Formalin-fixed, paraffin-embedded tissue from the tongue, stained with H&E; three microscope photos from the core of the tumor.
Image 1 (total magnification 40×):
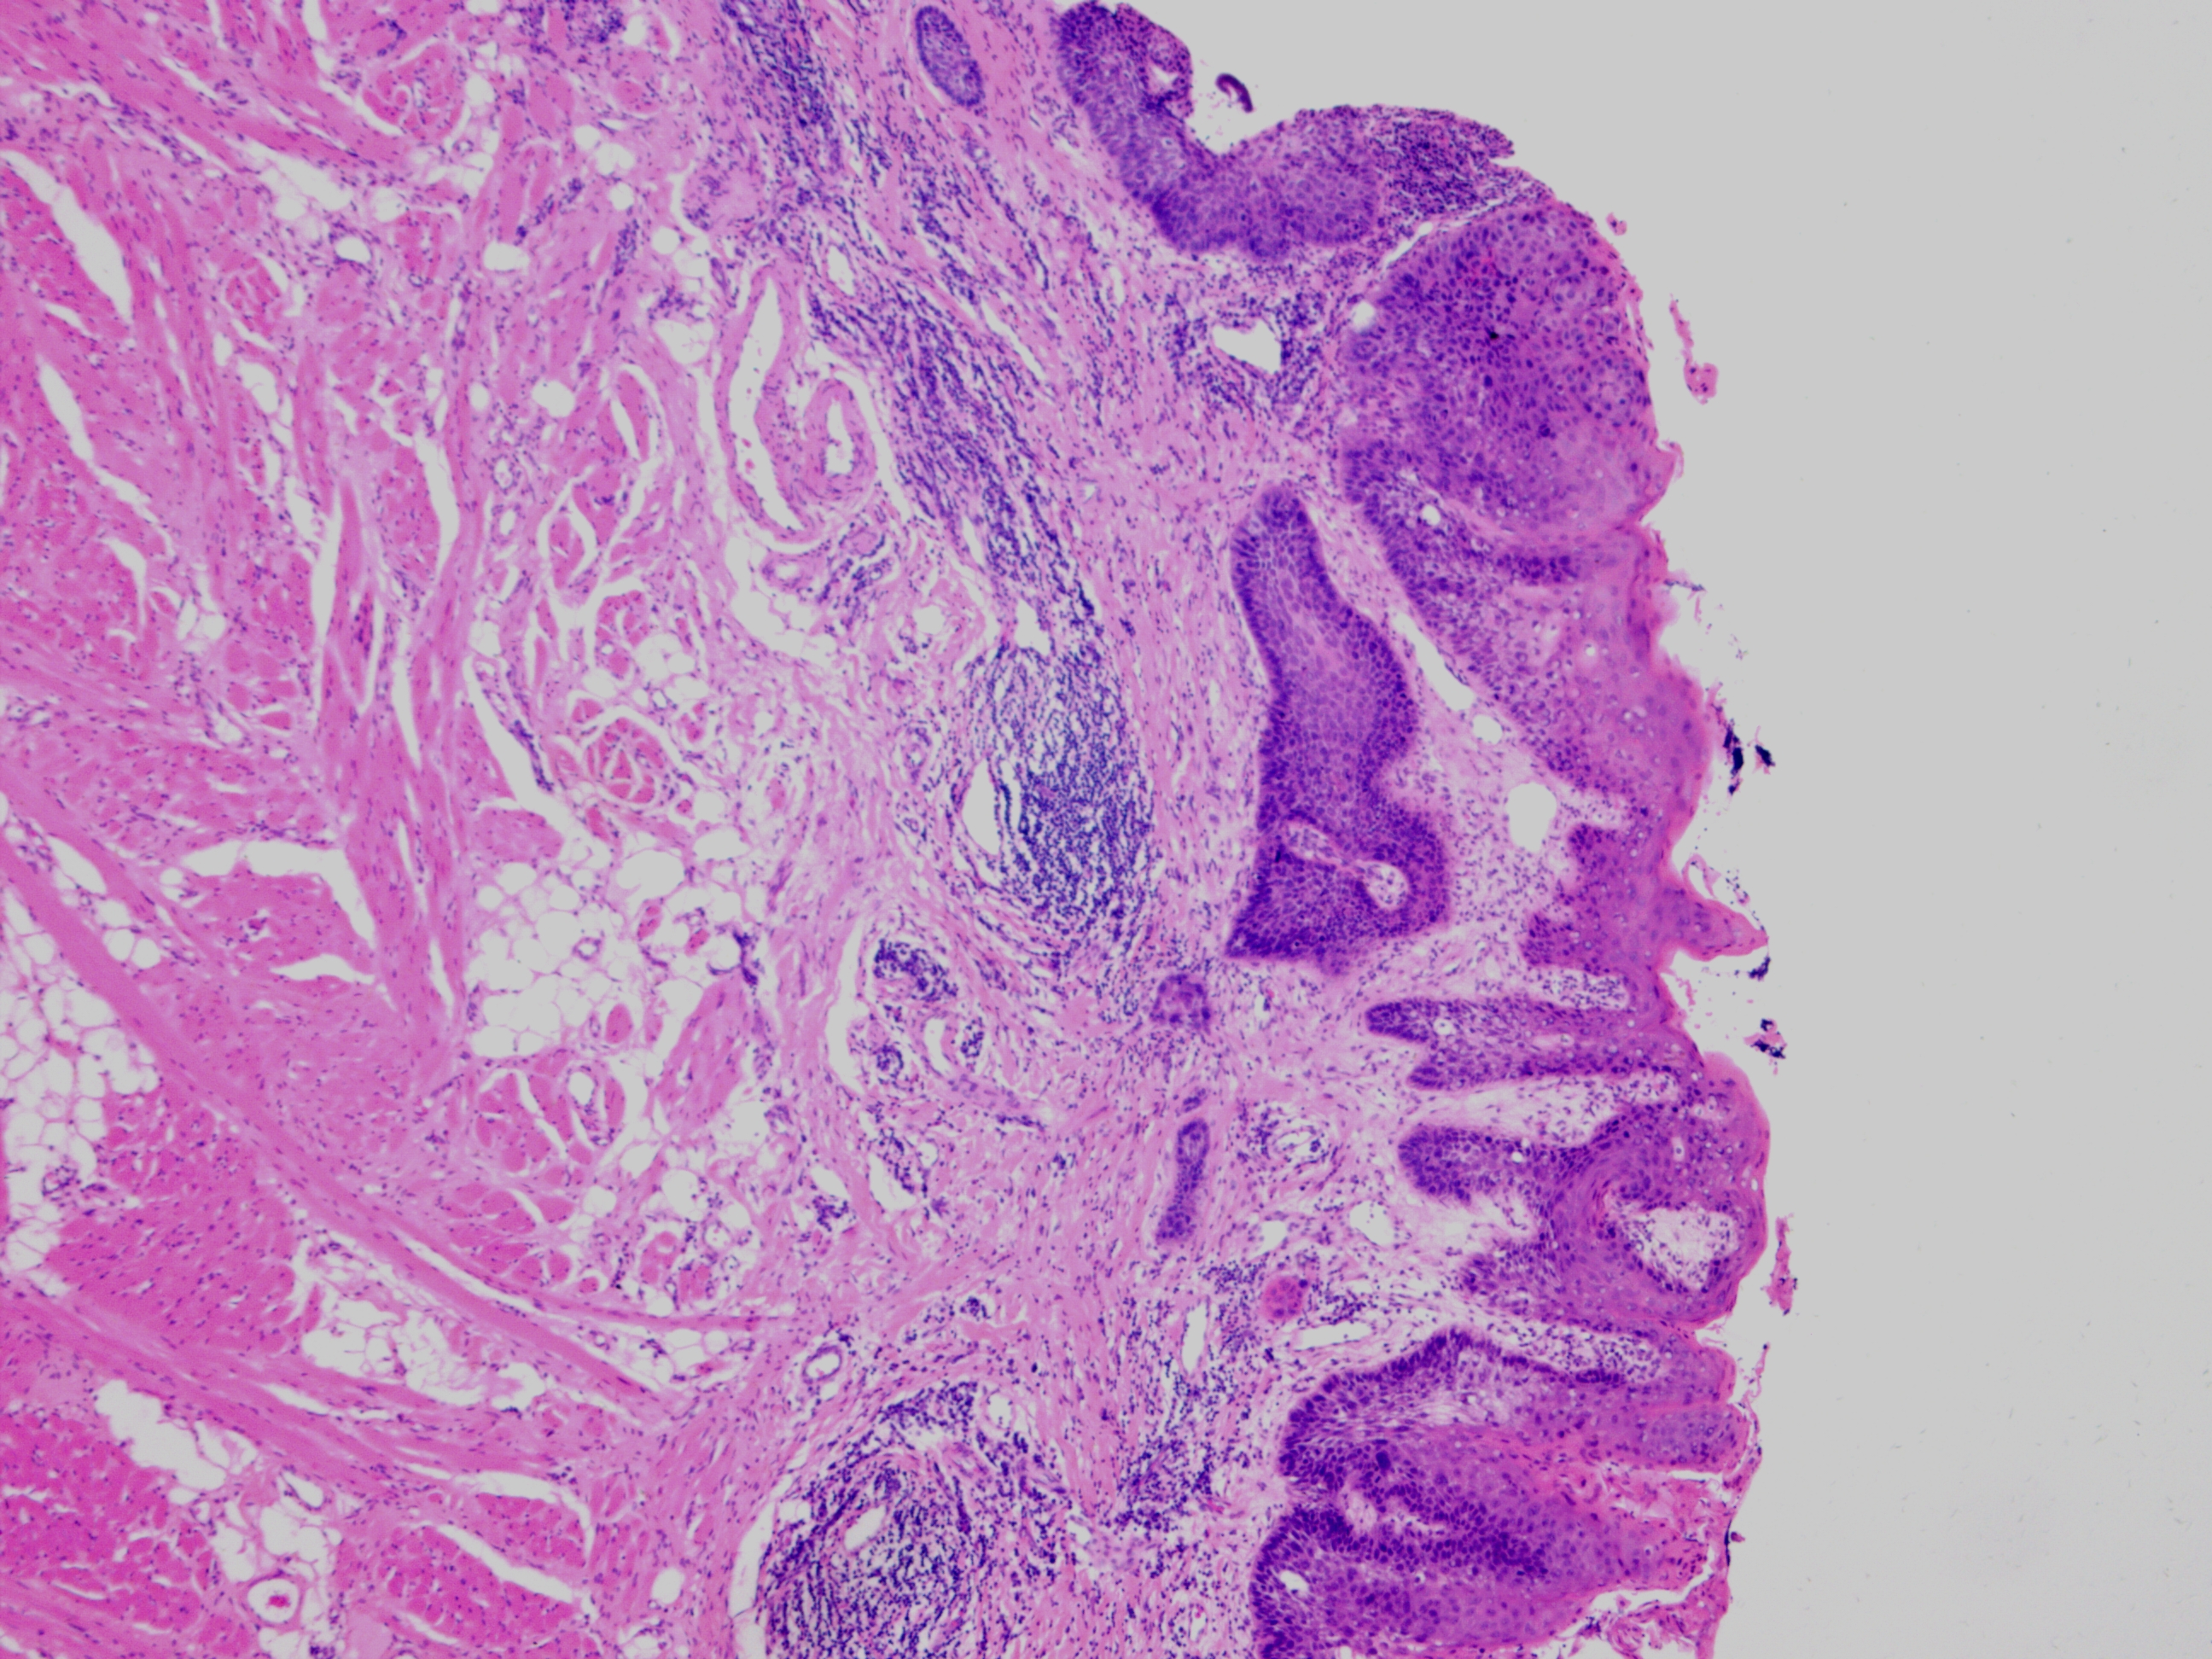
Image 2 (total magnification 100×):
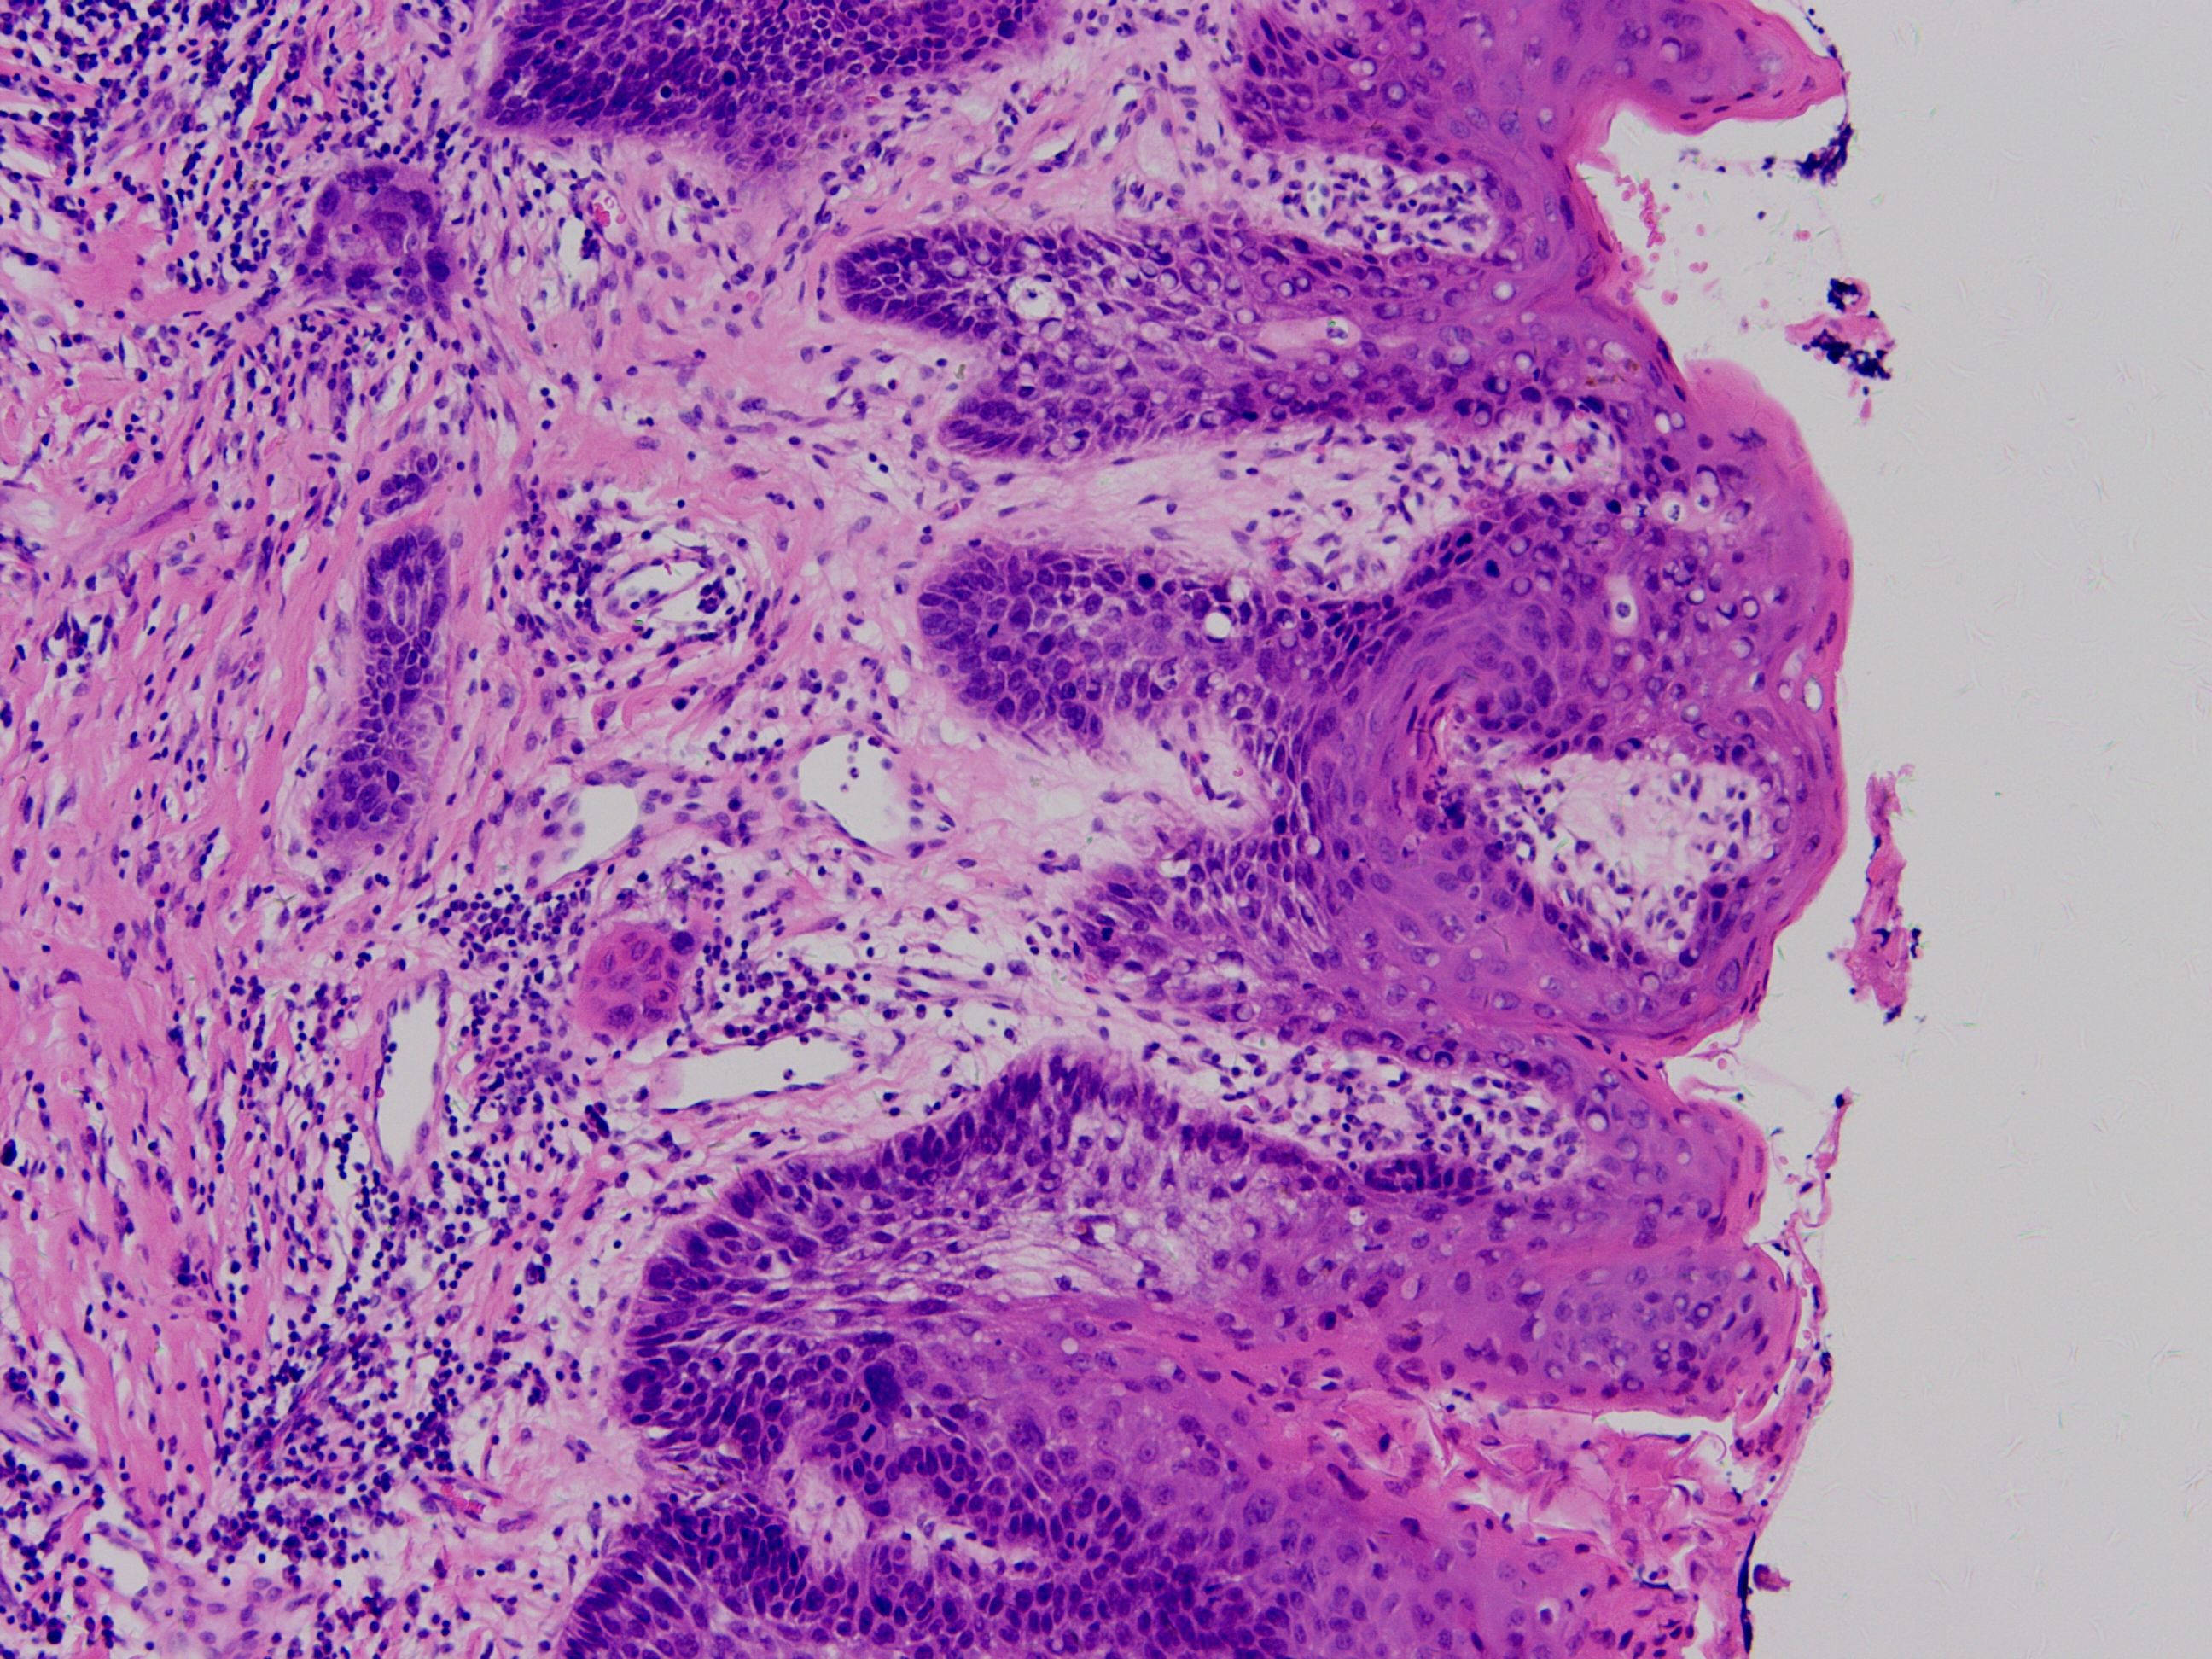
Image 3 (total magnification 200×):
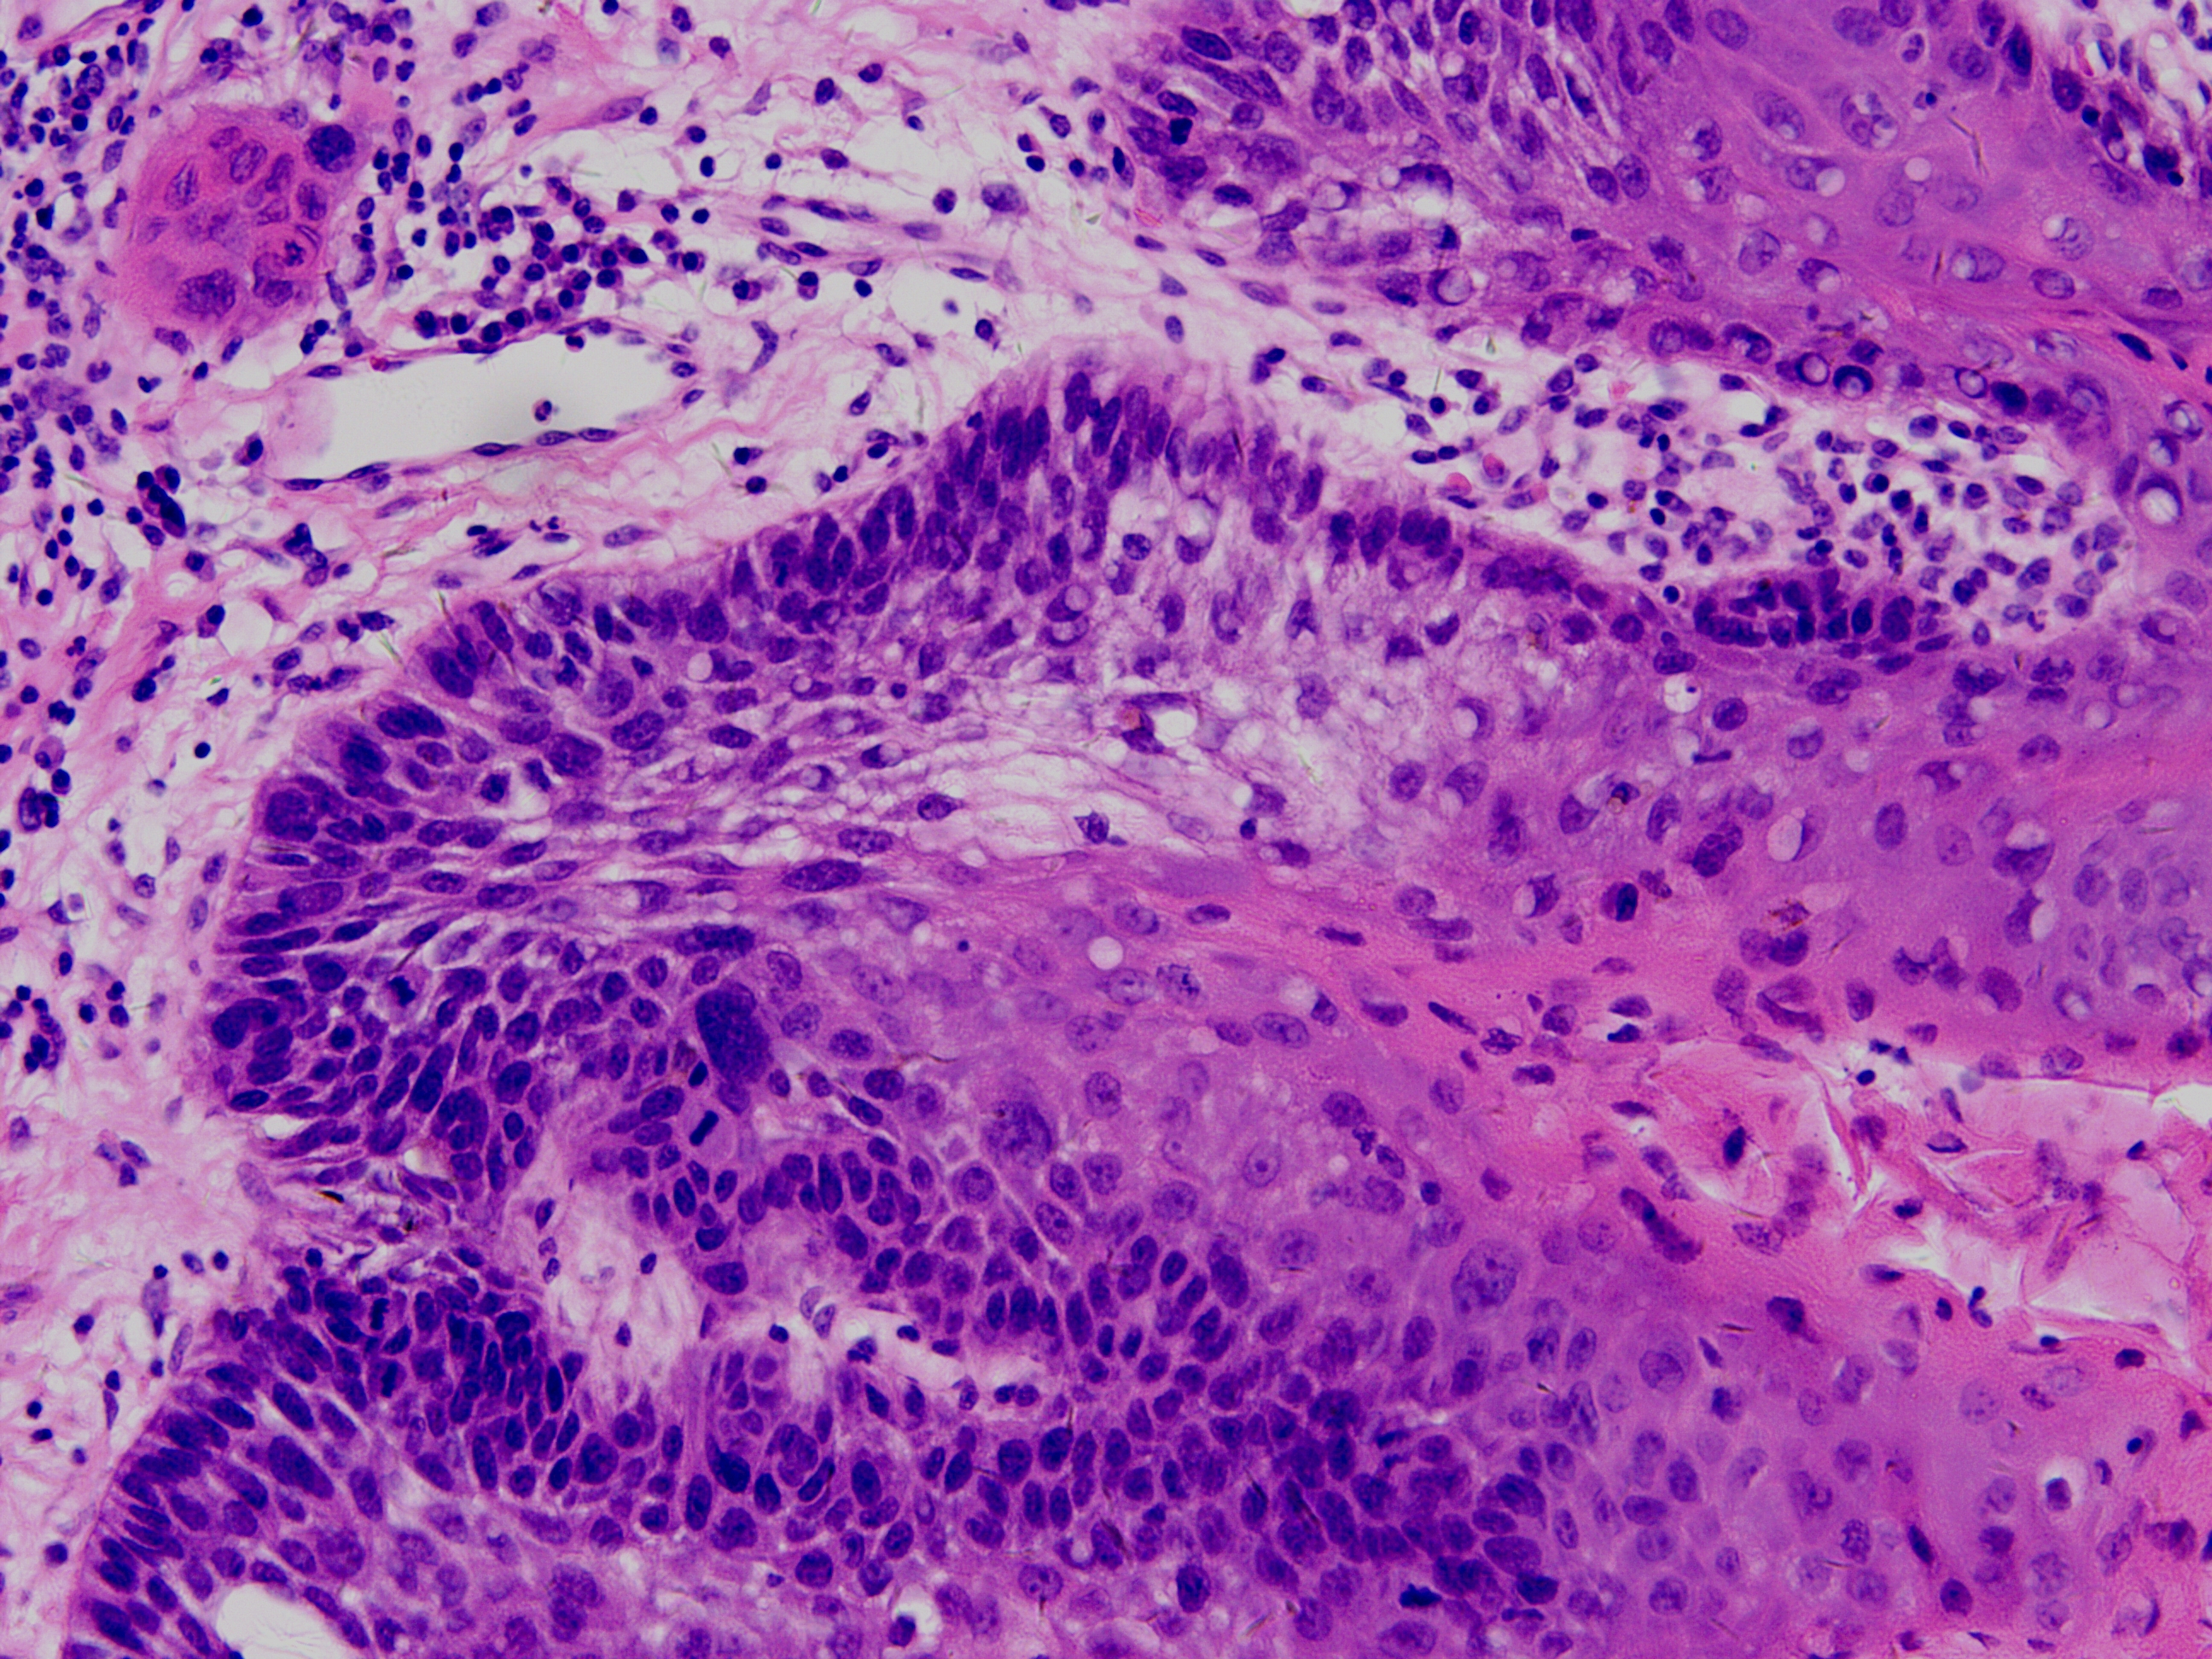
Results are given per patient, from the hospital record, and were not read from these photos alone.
Diagnosis: oral squamous cell carcinoma
Tumor differentiation: well differentiated
Perineural invasion (PNI): none recorded
Vascular invasion: none recorded
Lymph node metastasis: none recorded
Surgical margin: negative